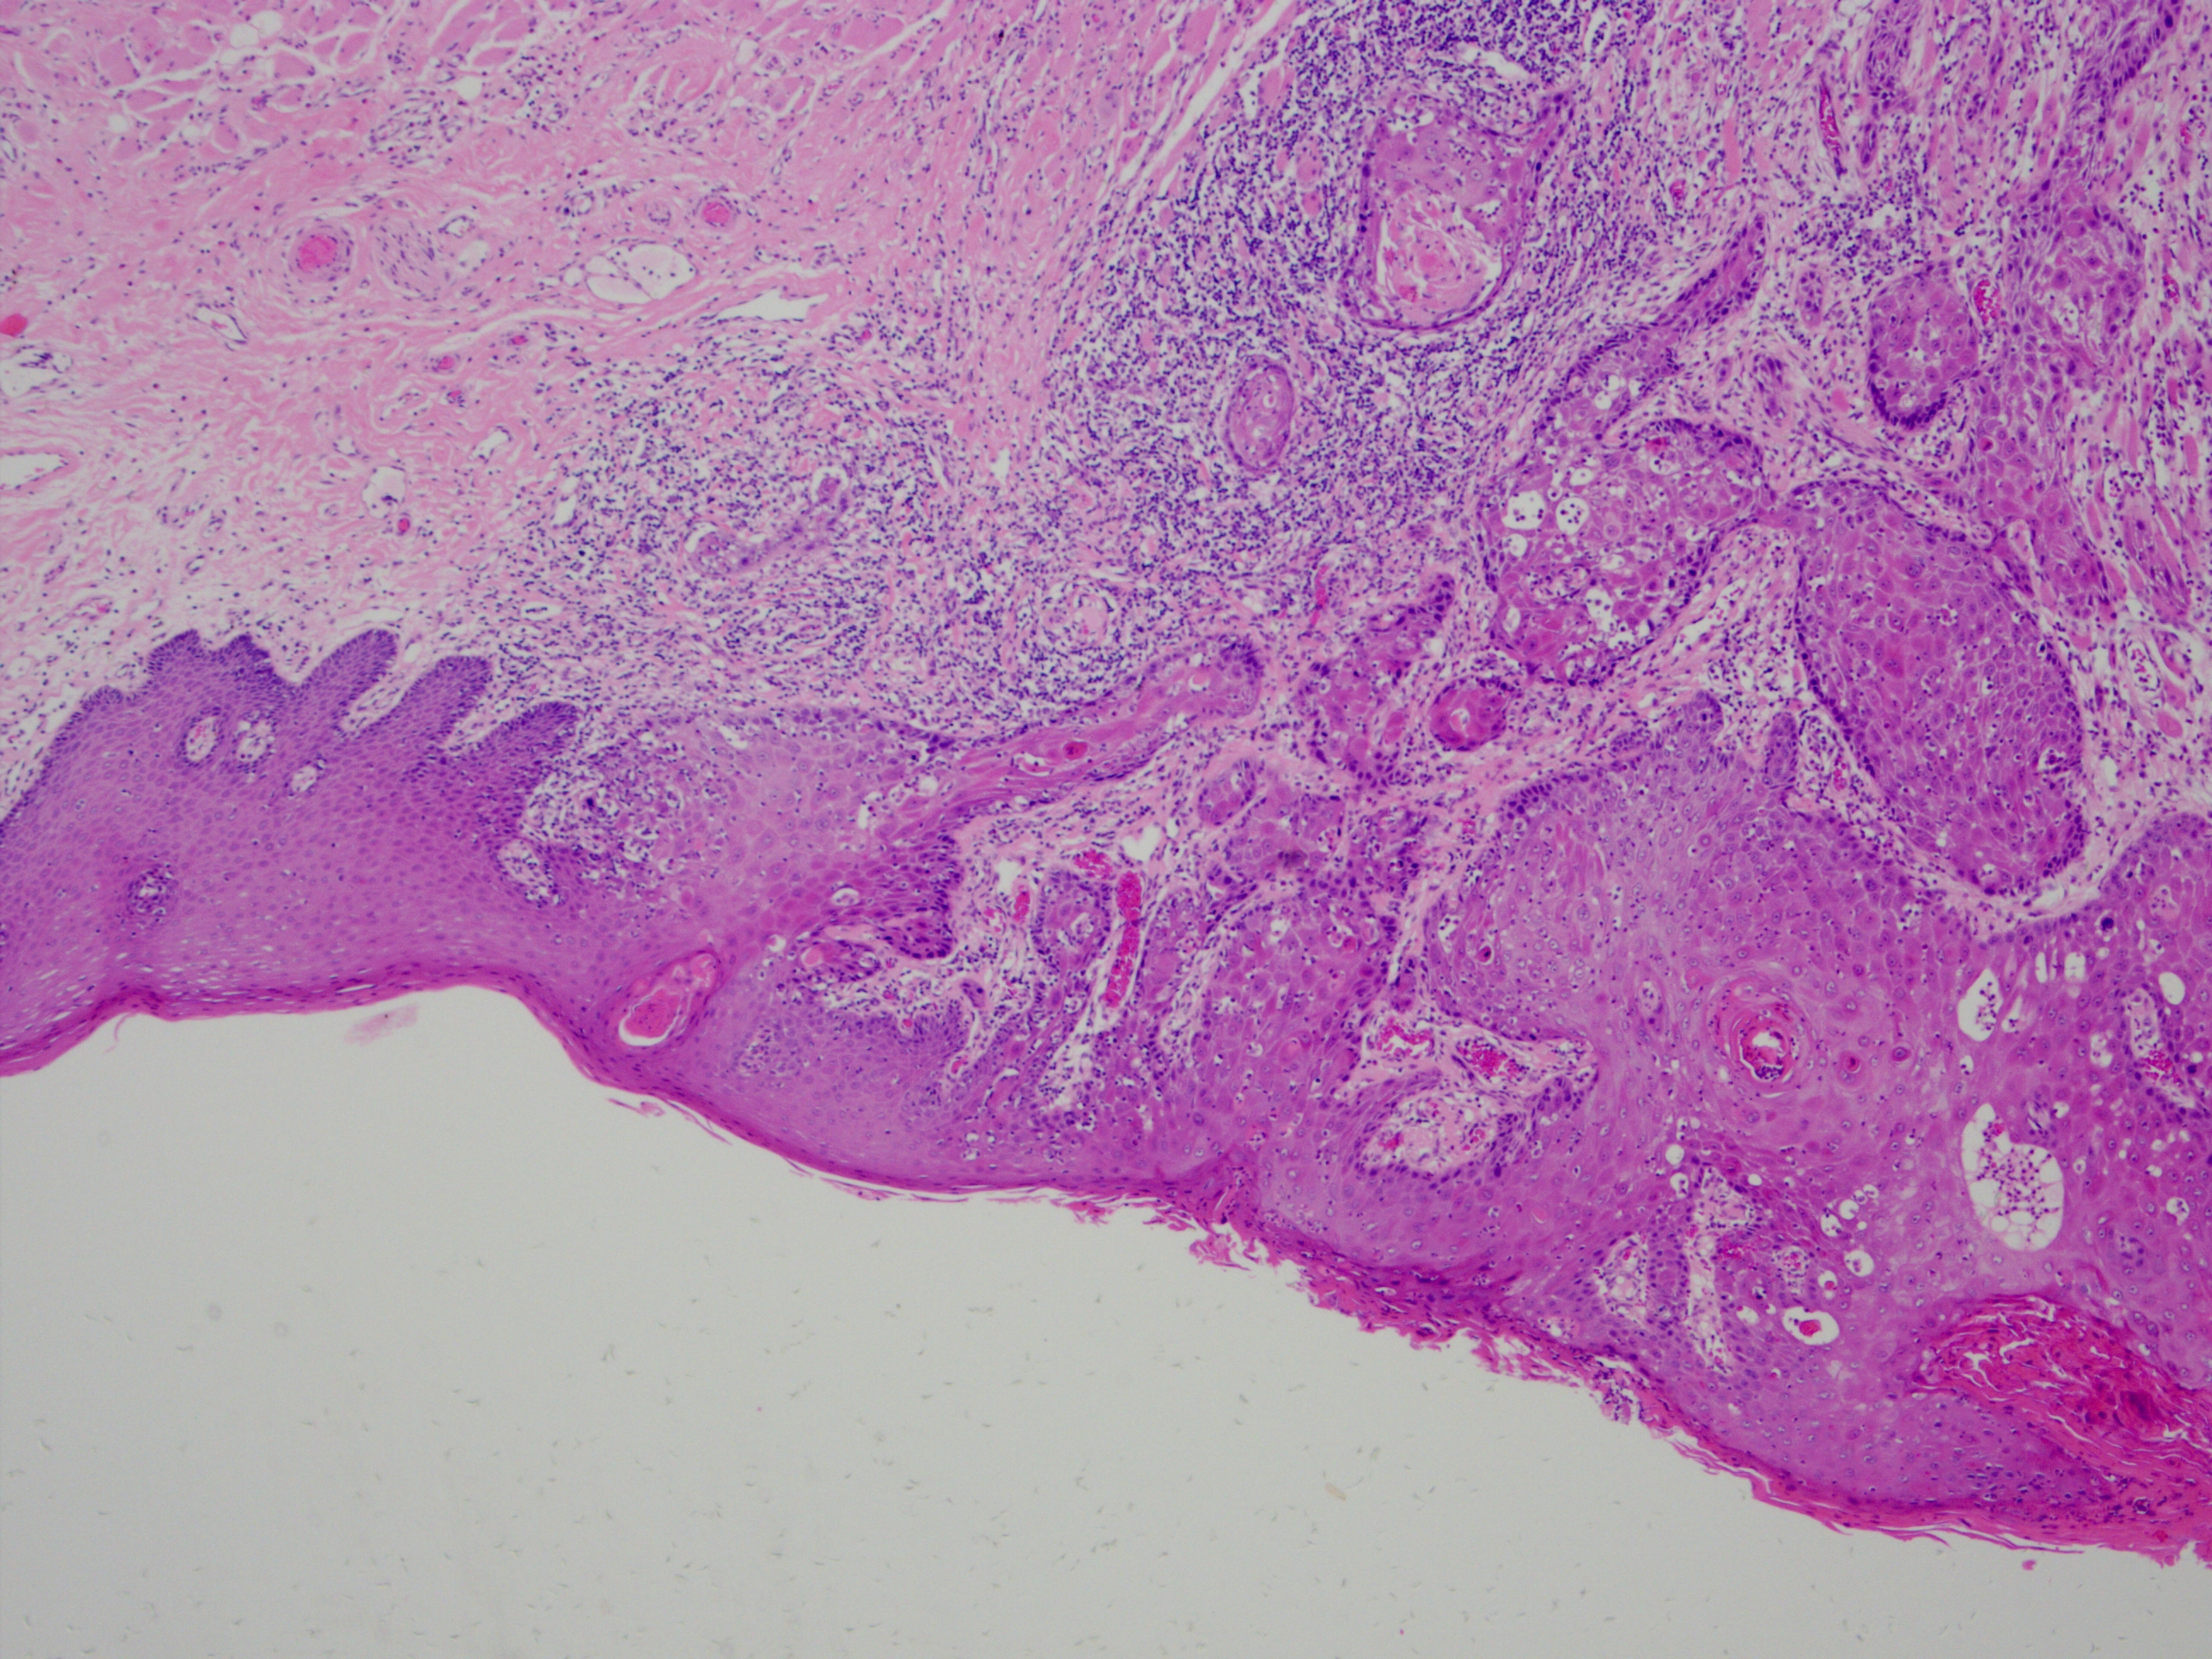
Figure 1. H&E, total magnification 40×.
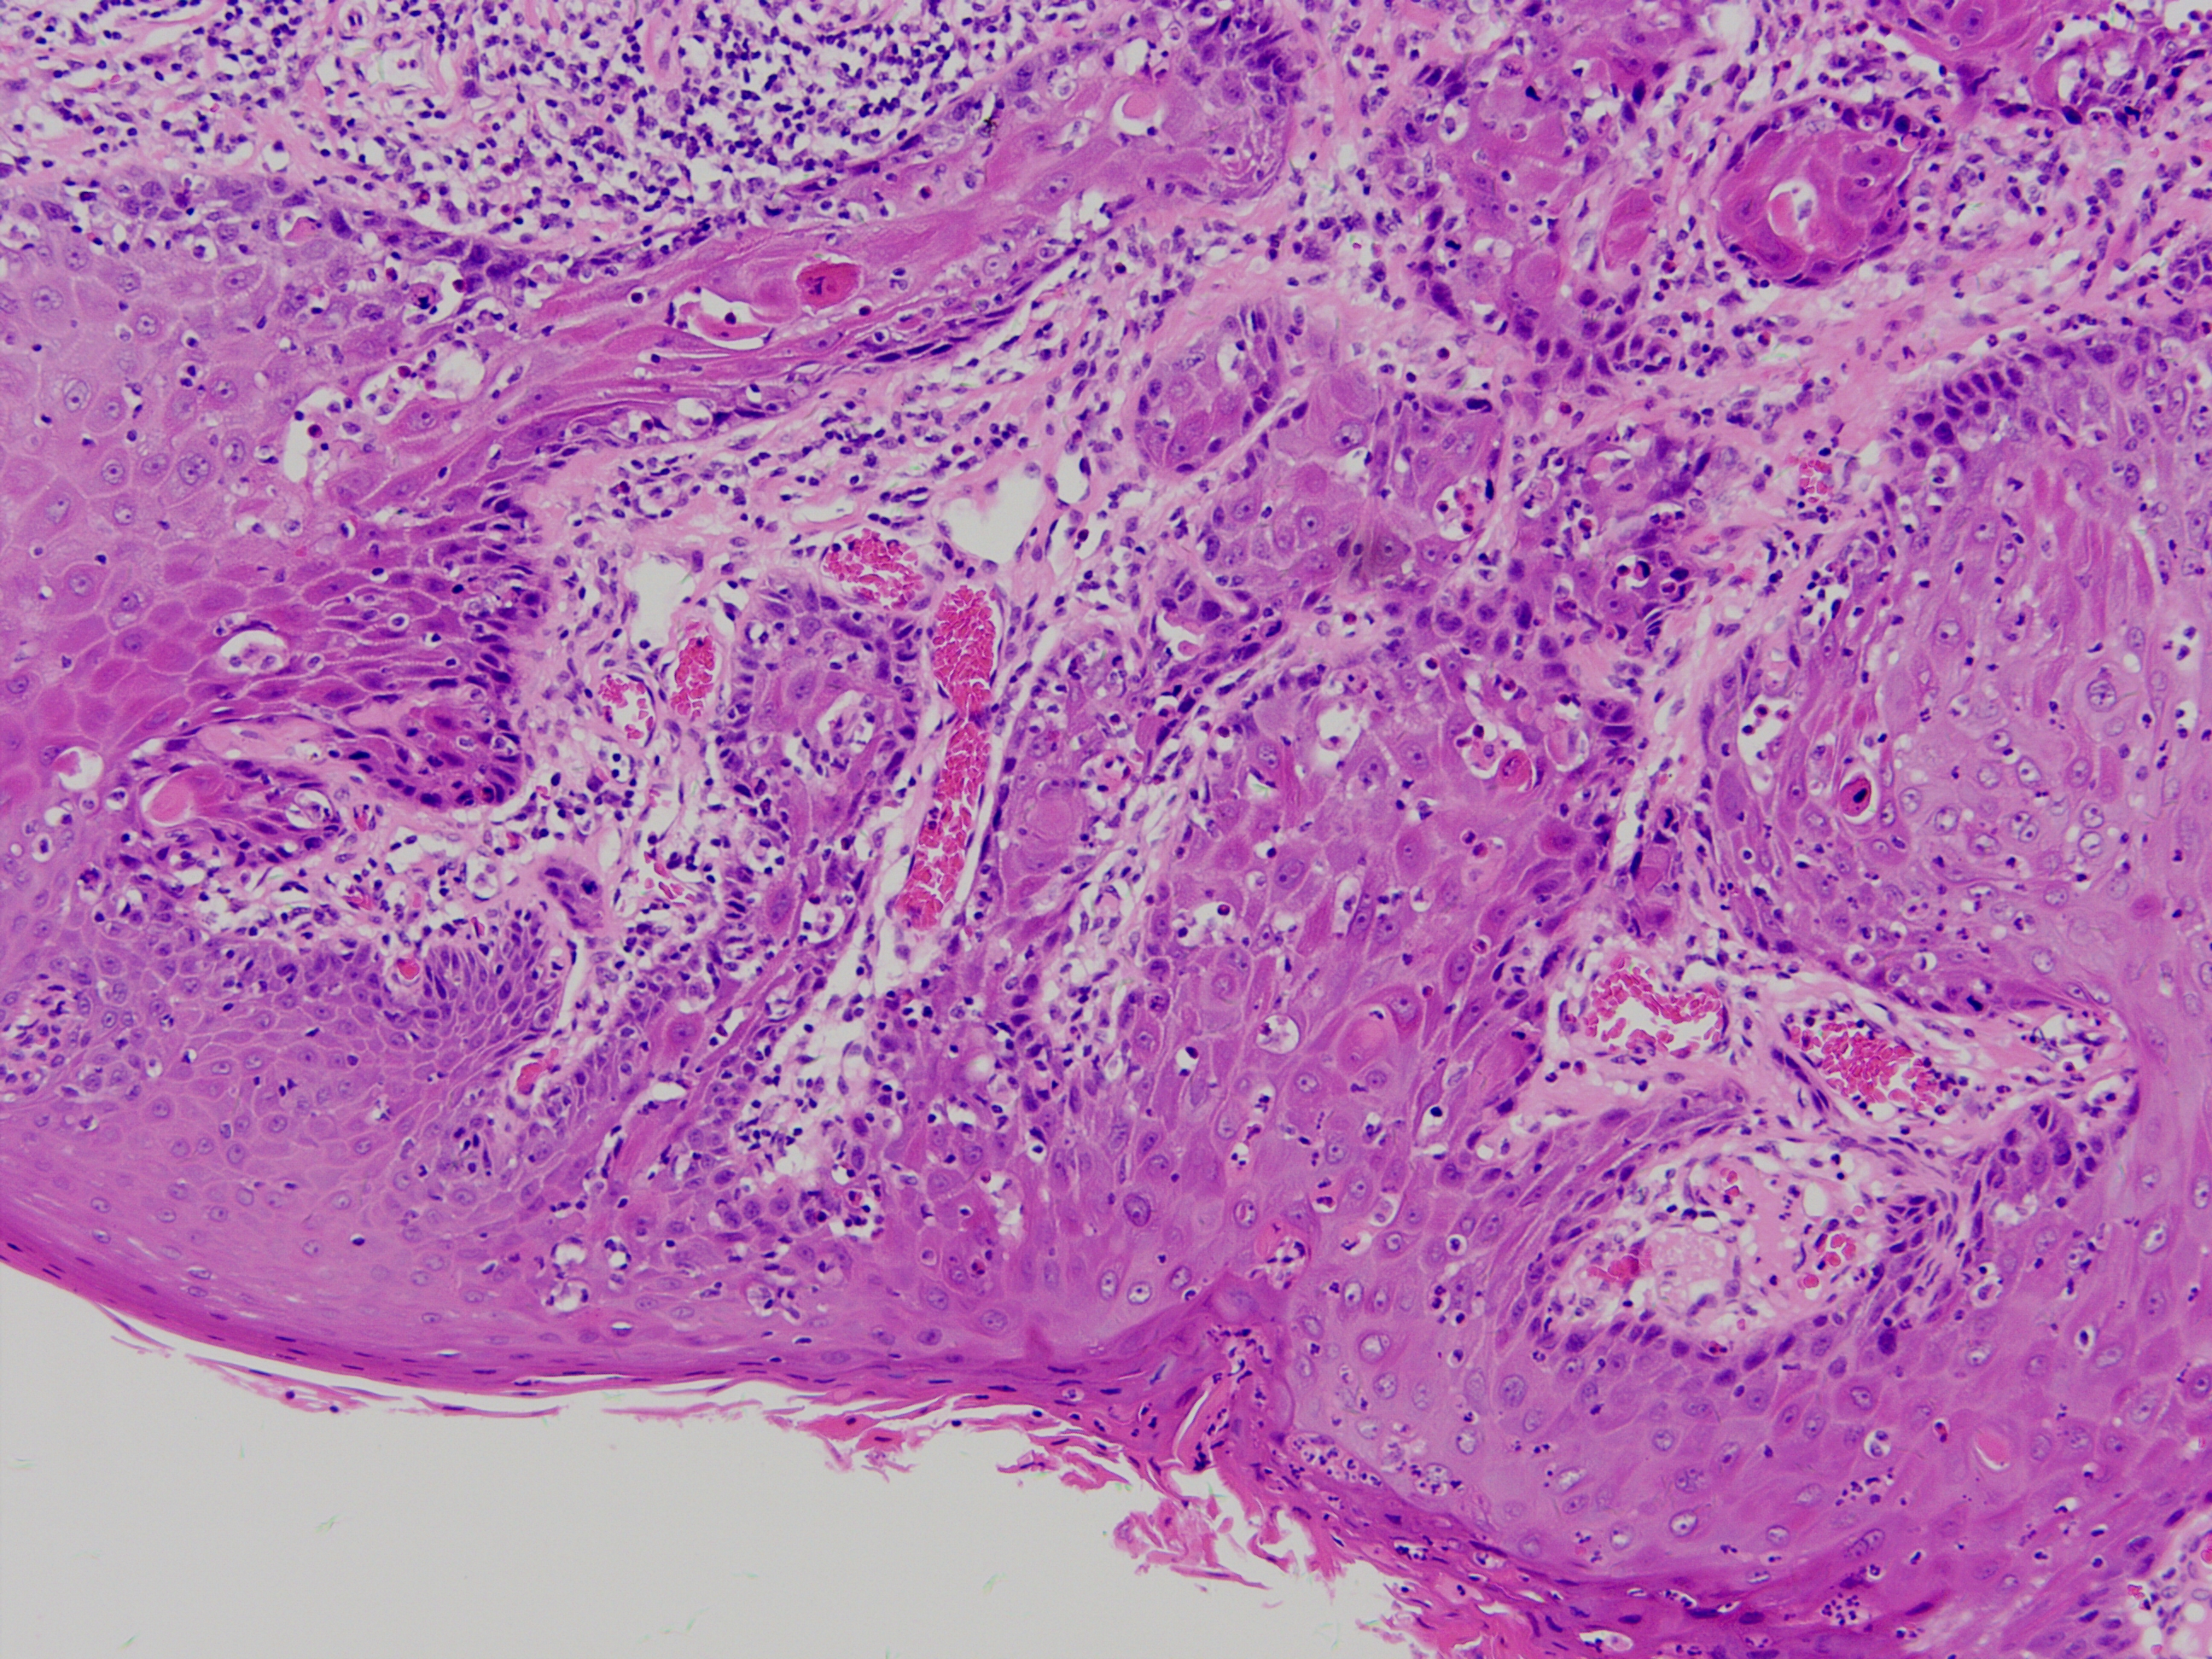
Figure 2. H&E, total magnification 100×.
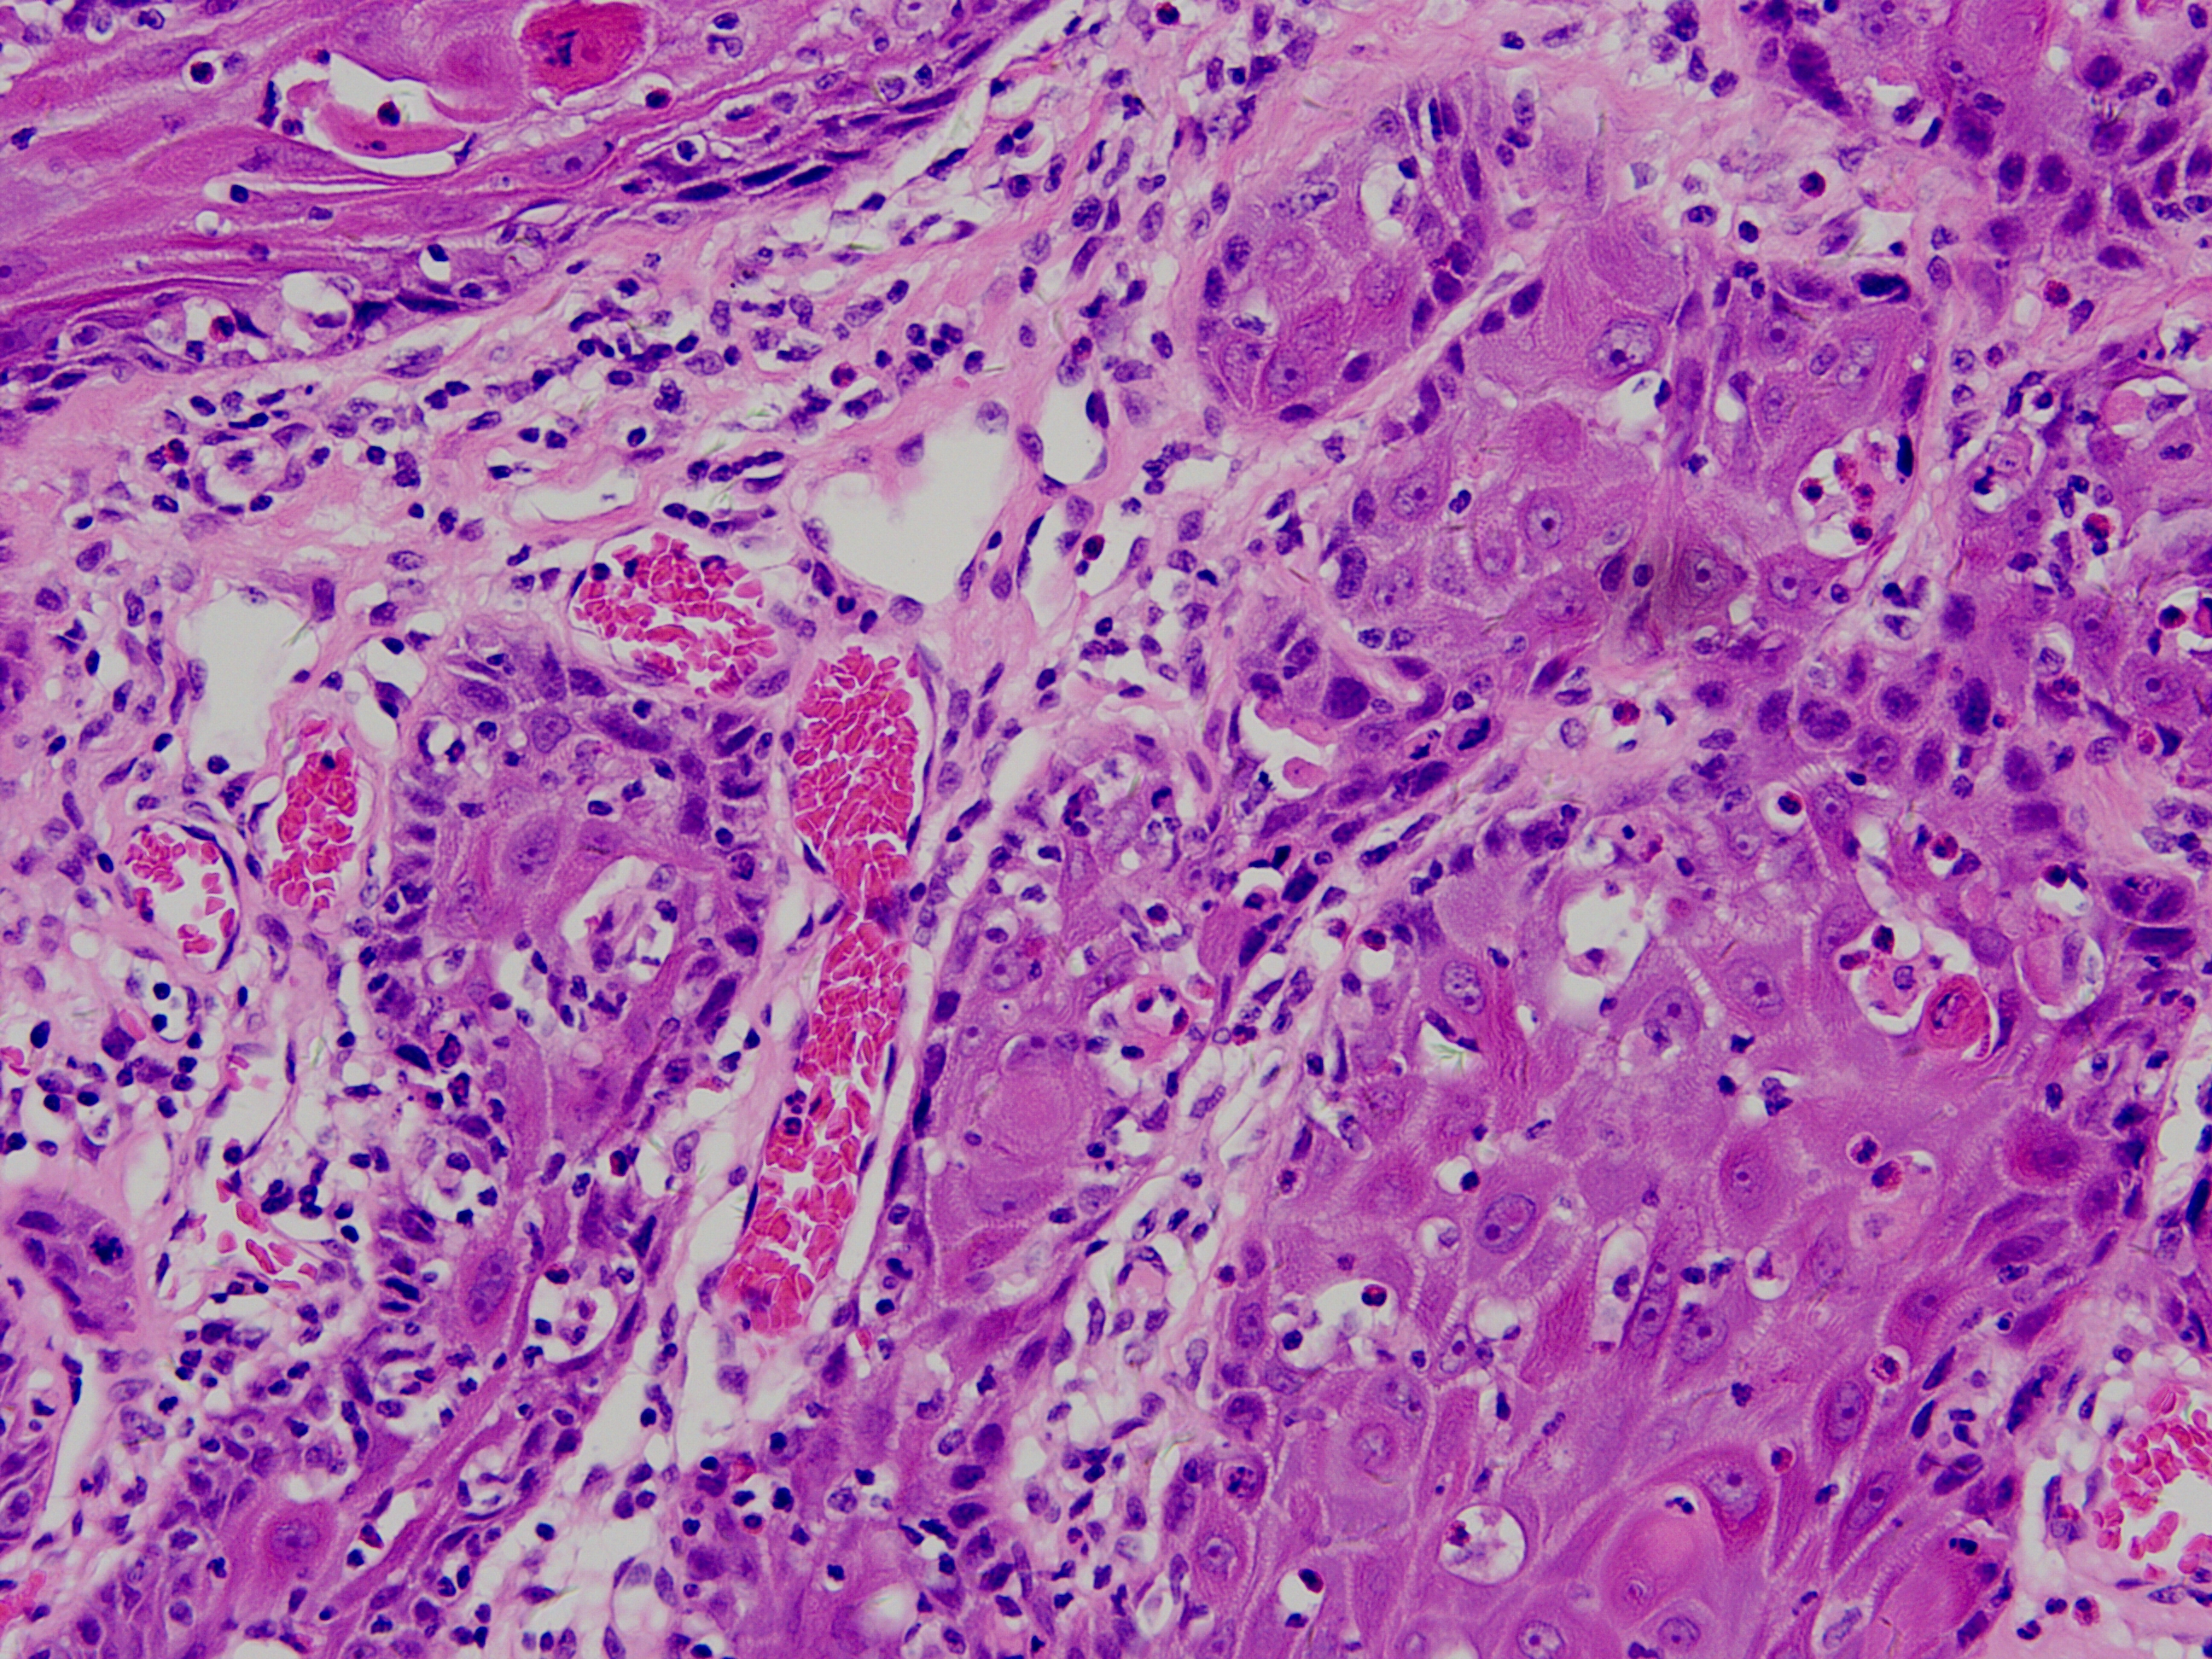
Figure 3. H&E, total magnification 200×.
H&E section from the tongue showing the lesion.
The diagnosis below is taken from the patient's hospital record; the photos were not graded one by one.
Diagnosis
Well differentiated squamous cell carcinoma (G1).